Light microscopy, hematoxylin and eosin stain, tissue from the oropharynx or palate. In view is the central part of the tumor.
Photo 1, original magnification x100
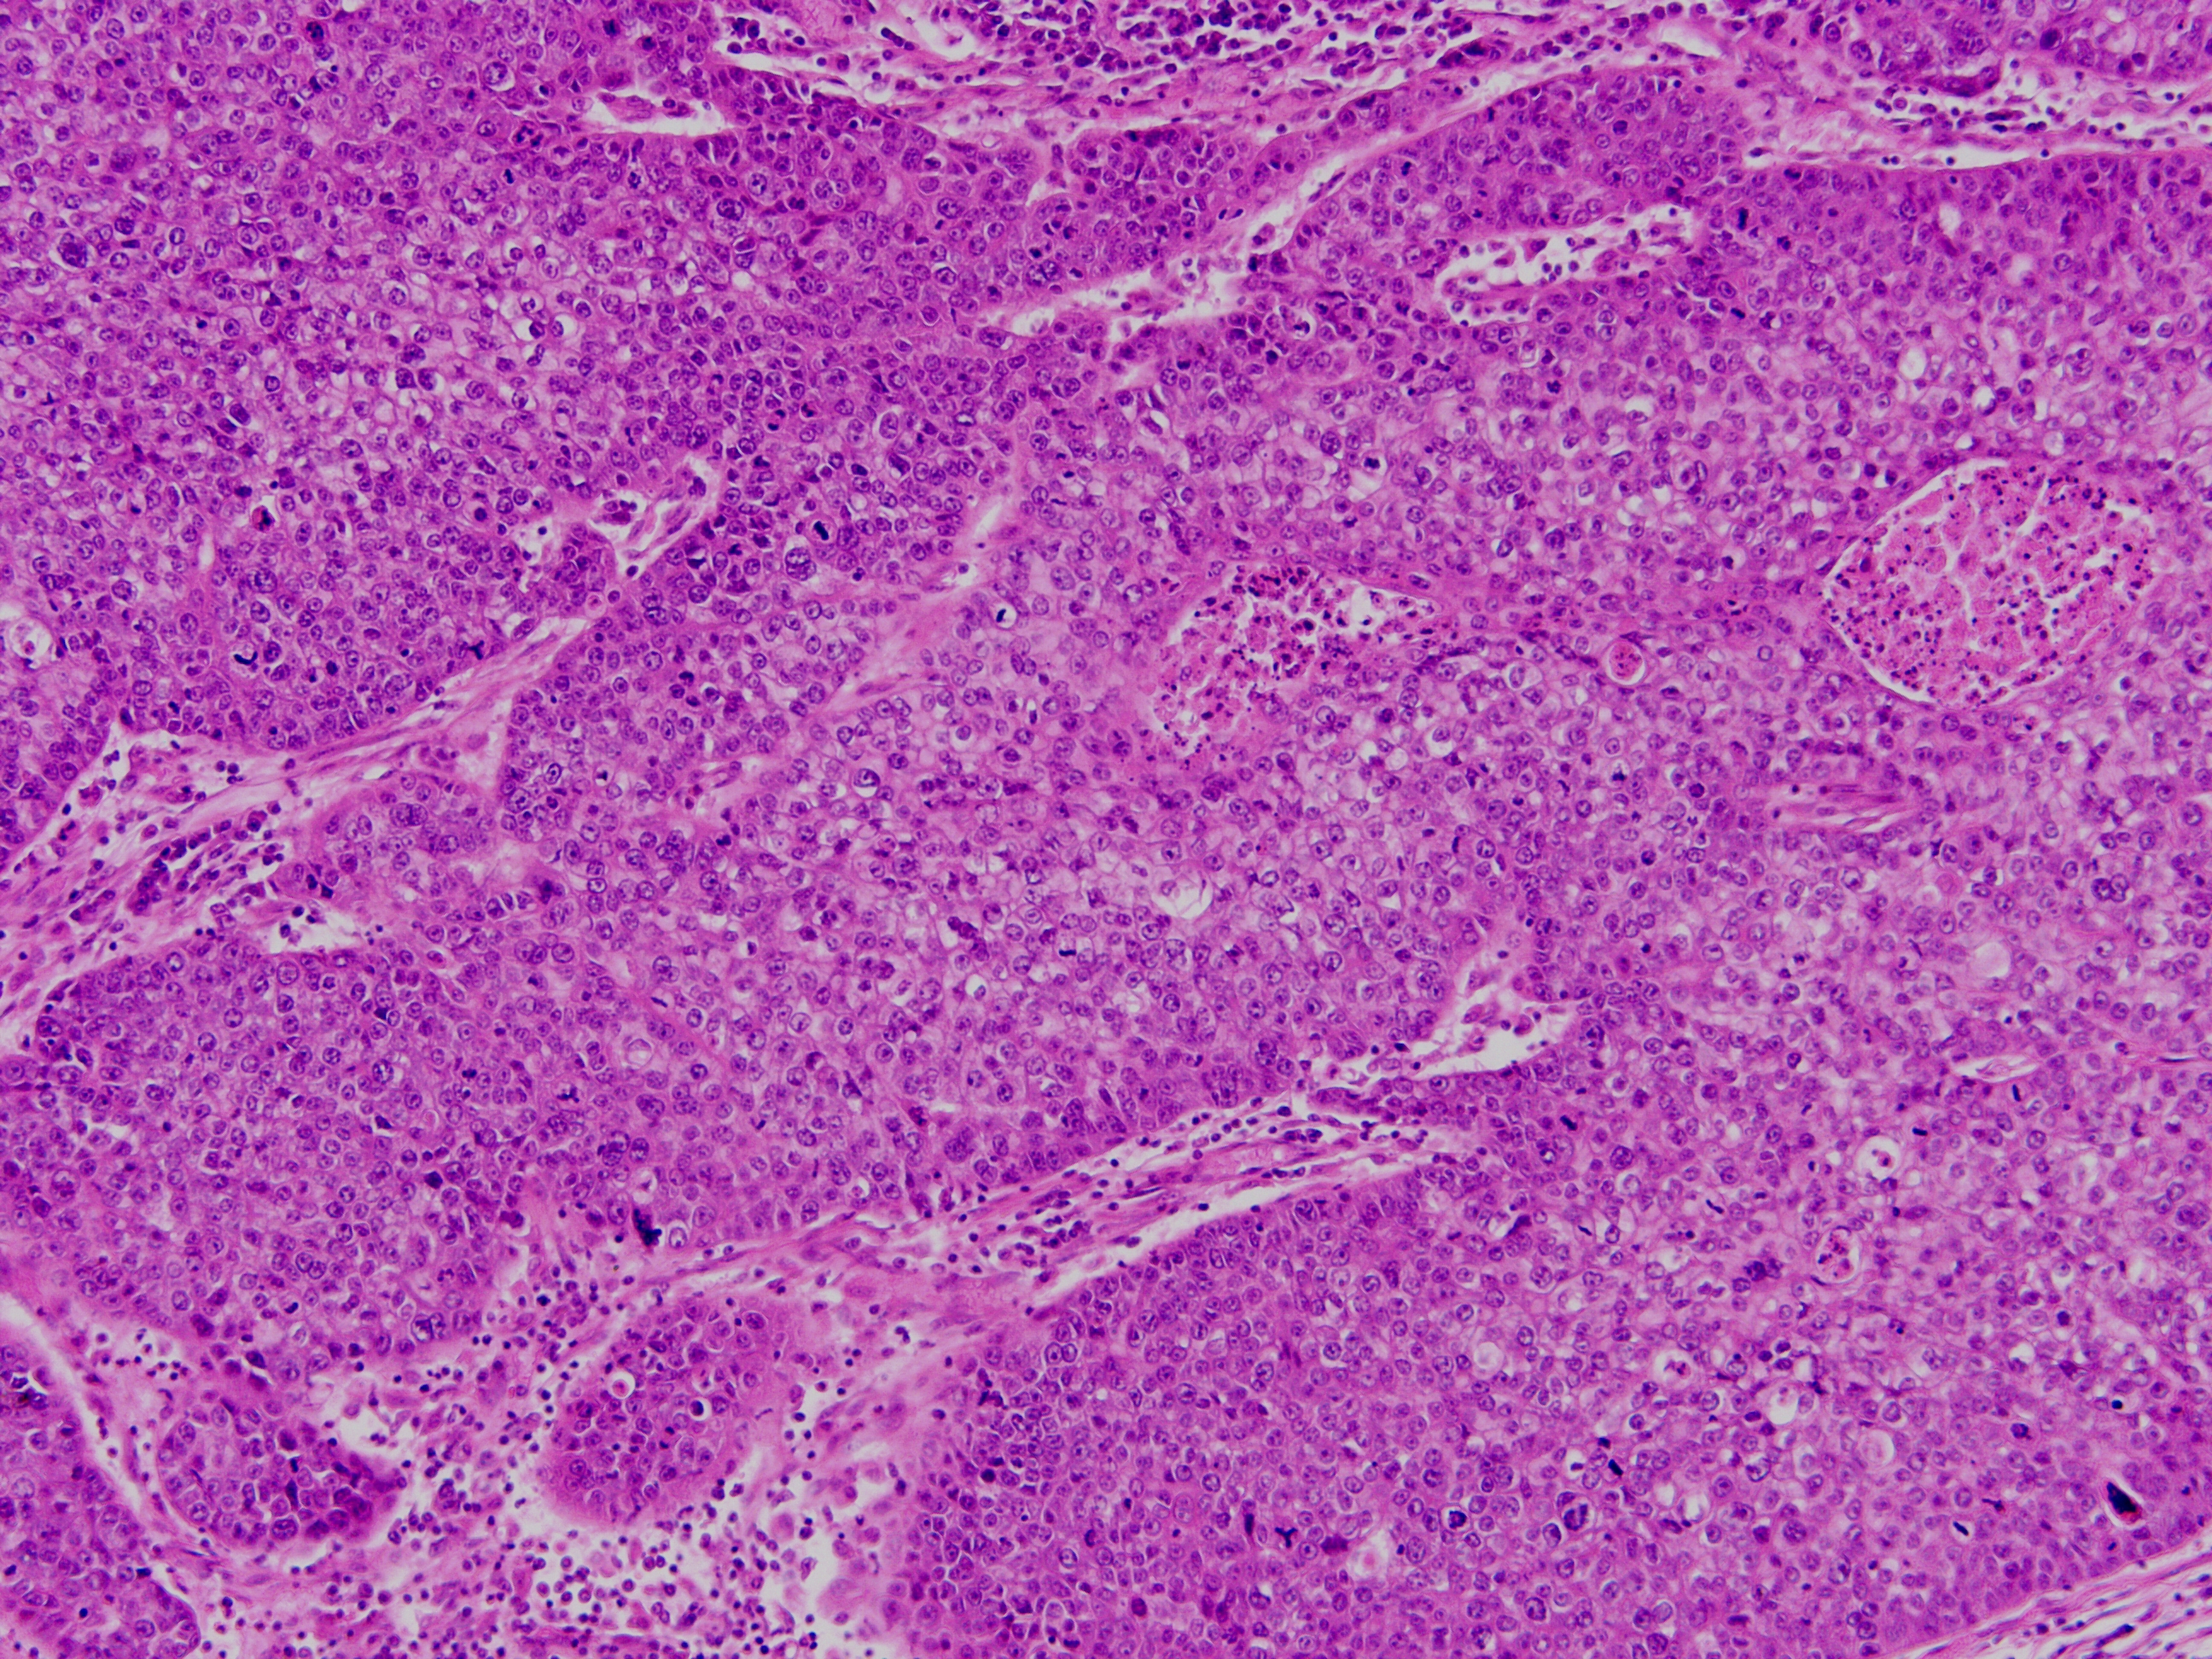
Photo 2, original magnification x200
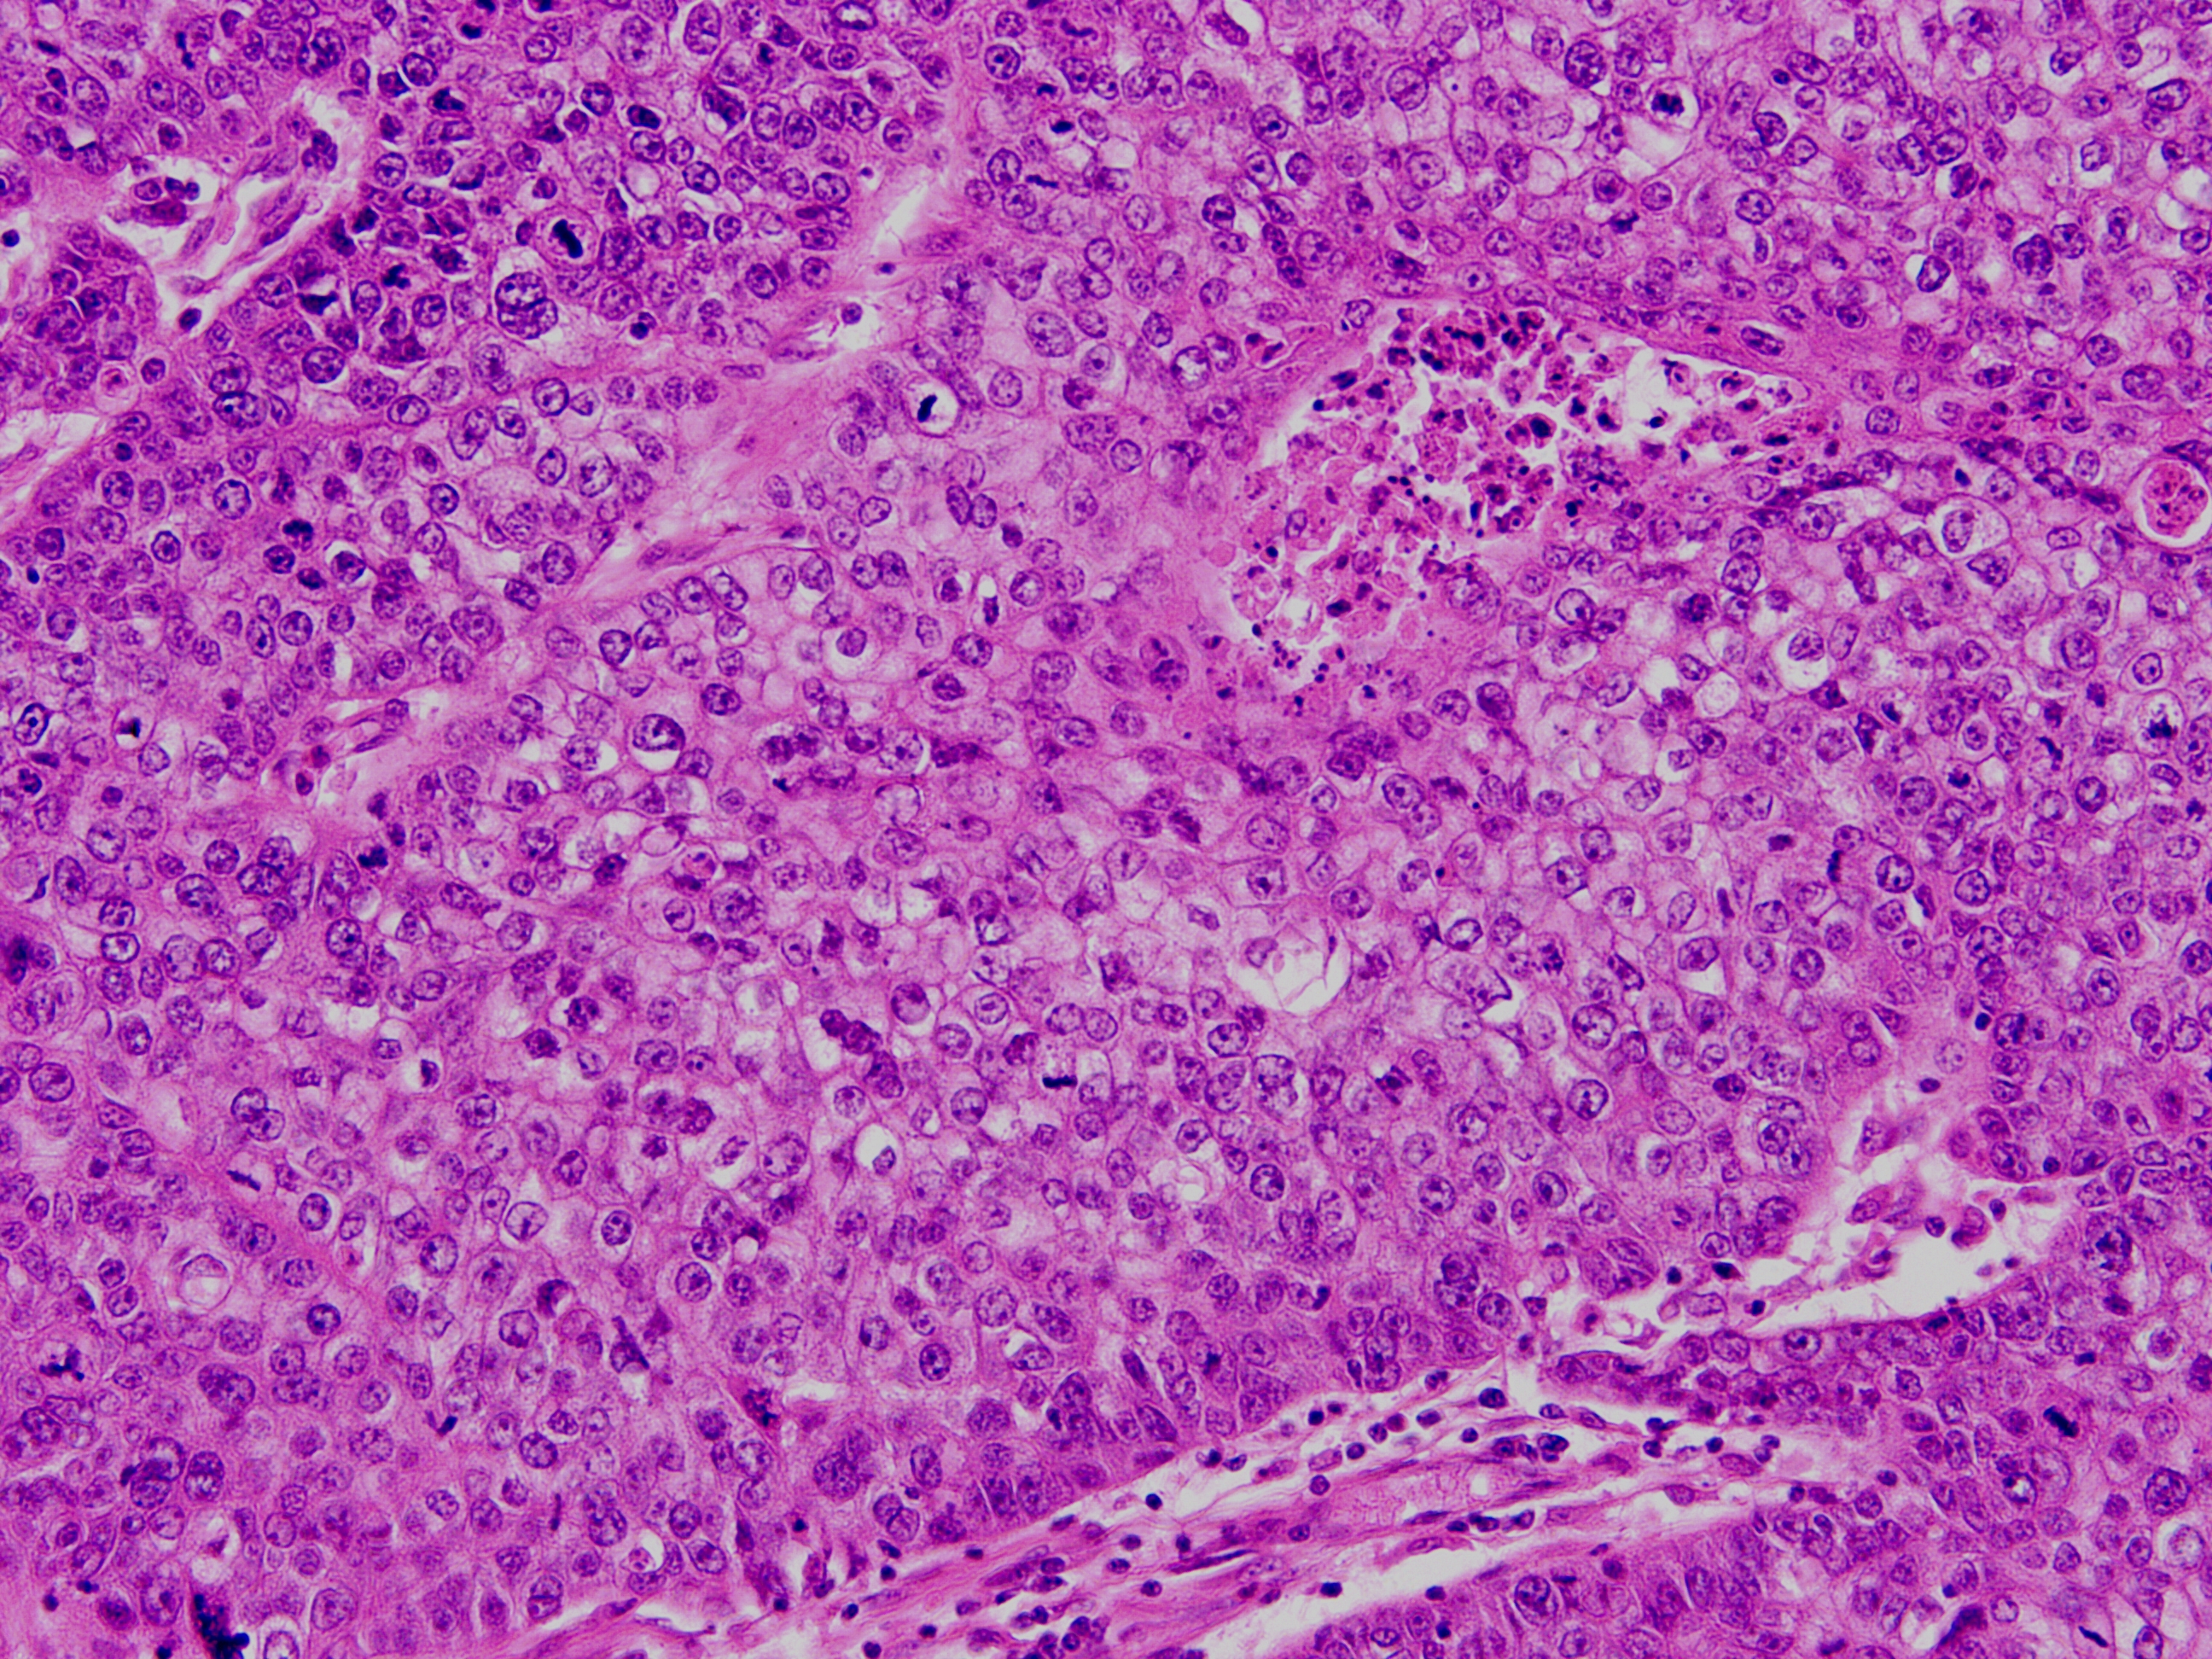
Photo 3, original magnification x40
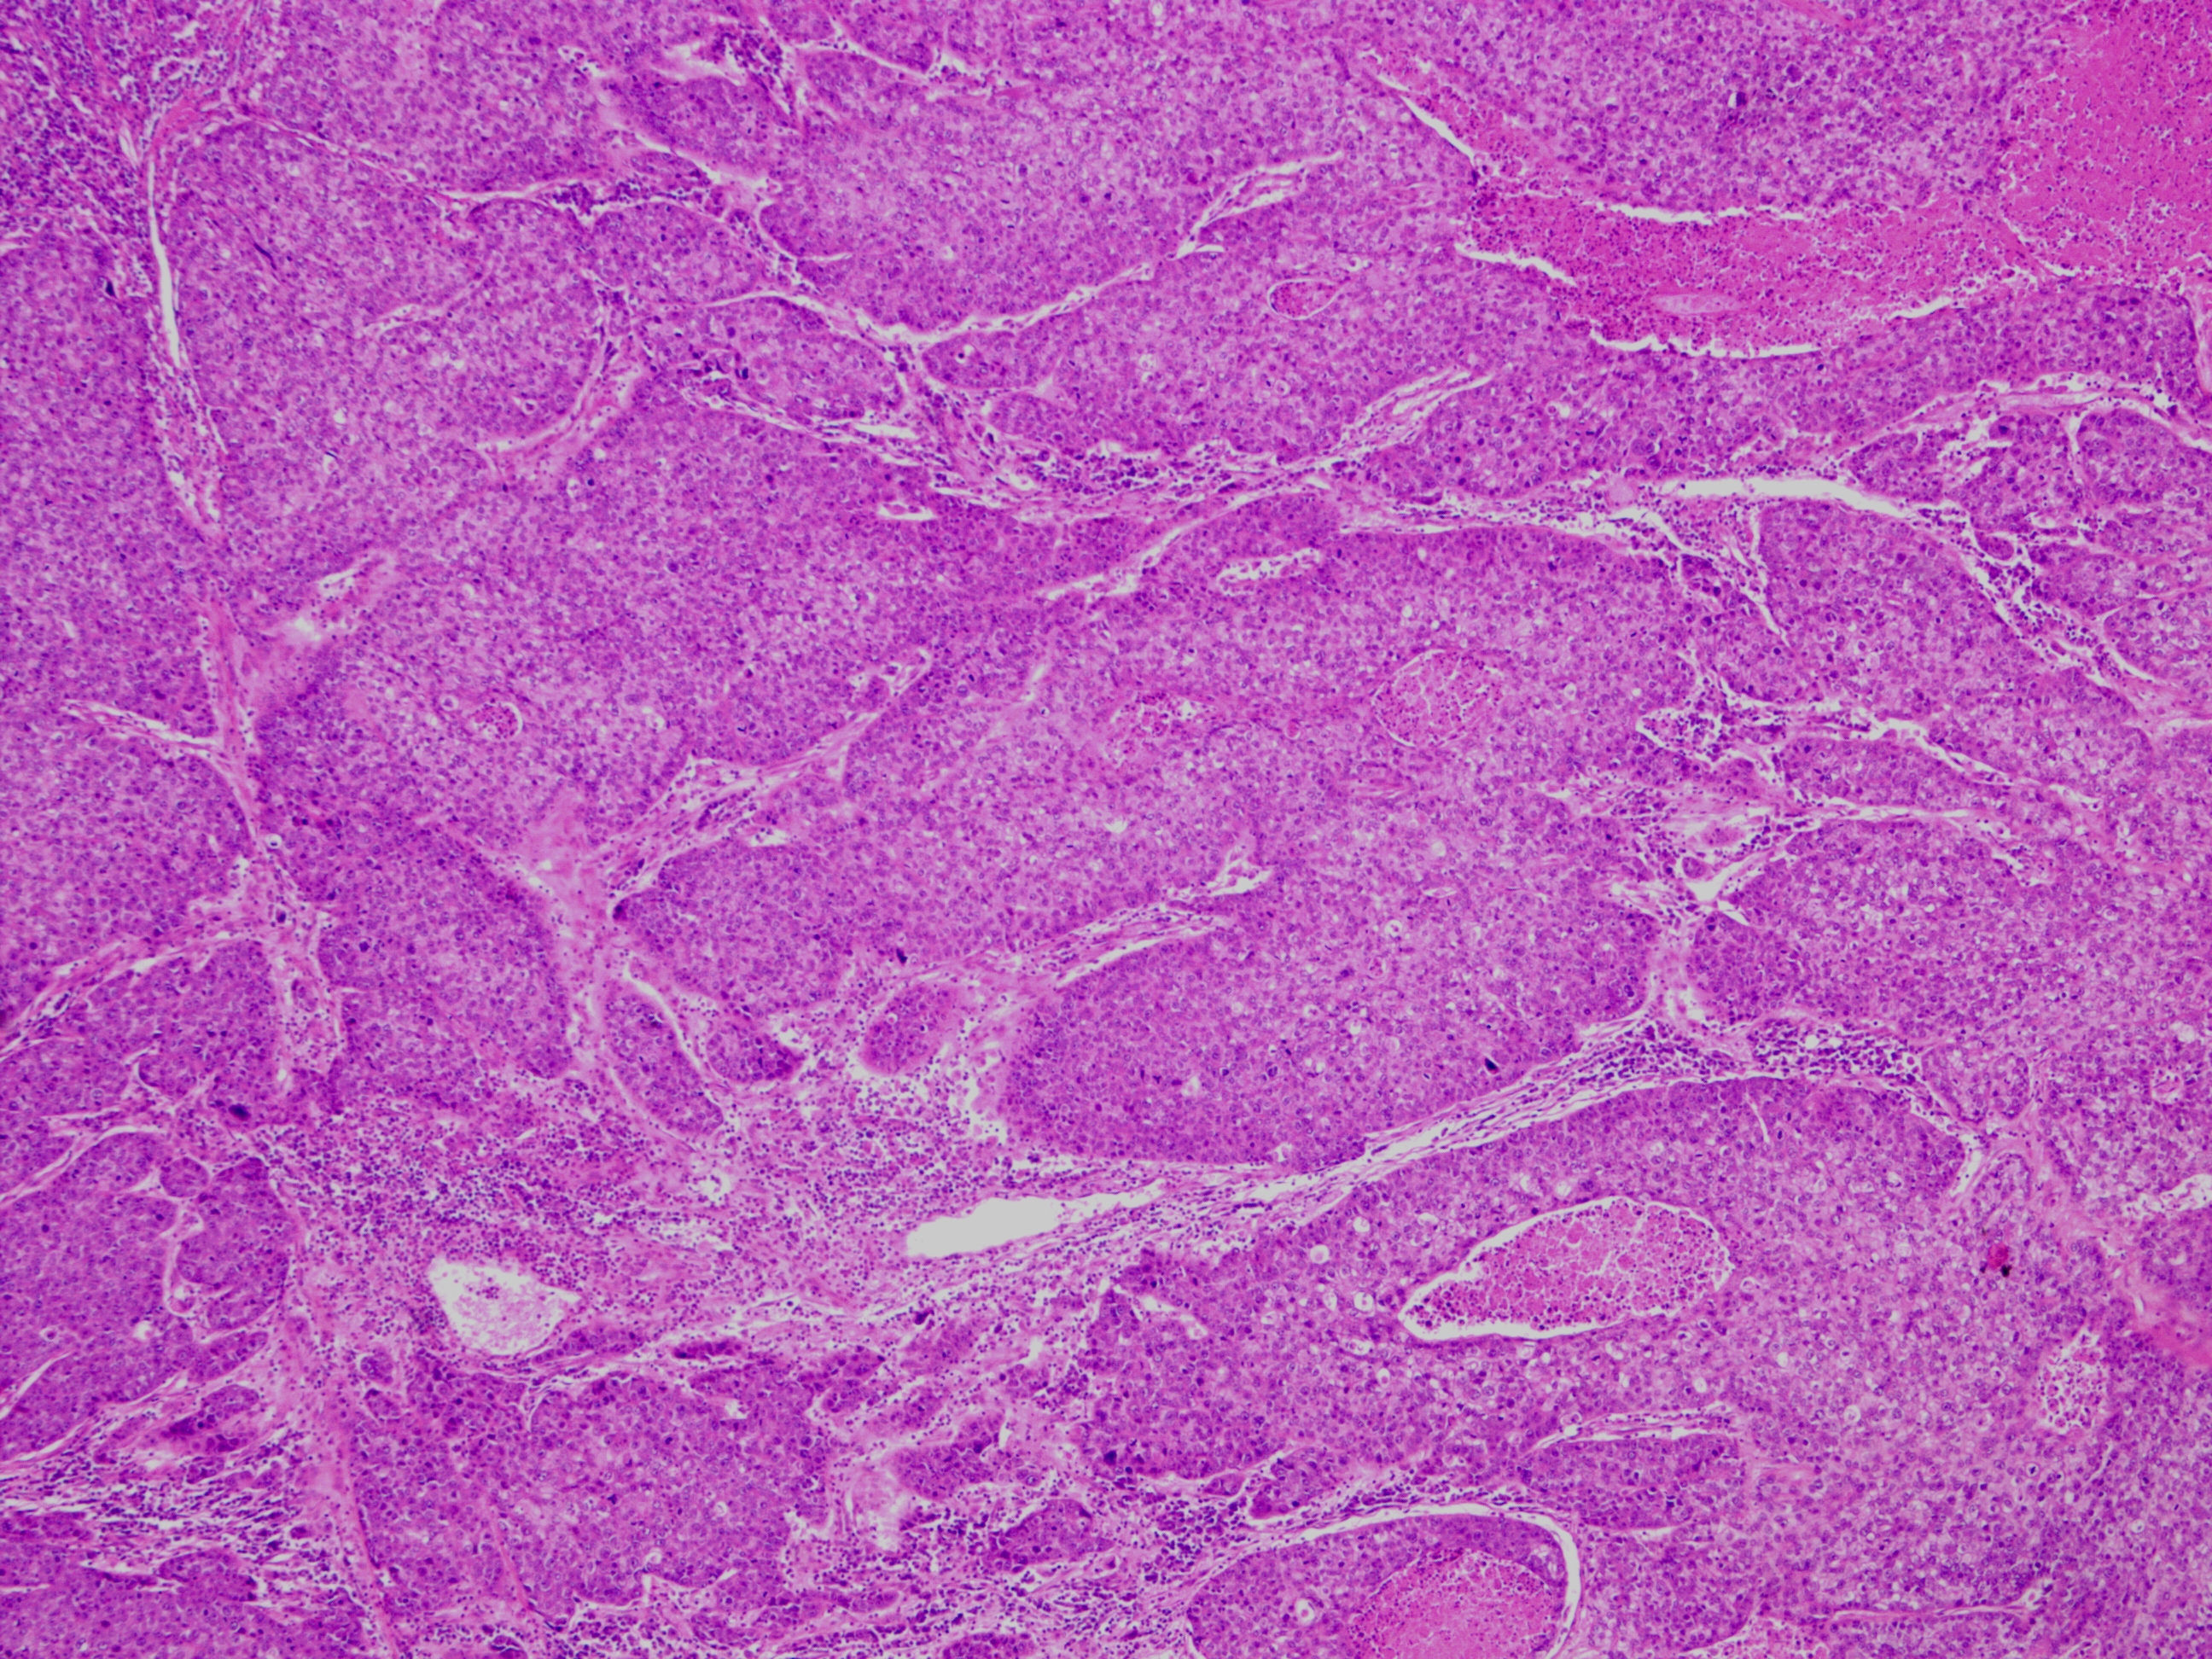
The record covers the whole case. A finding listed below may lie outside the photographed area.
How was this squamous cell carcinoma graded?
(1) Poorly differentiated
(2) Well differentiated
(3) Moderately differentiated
Poorly differentiated (option 1).
Recorded findings include intravascular tumor emboli and metastasis to head and neck lymph nodes. There is no record of perineural invasion. The record gives the resection margin as negative.